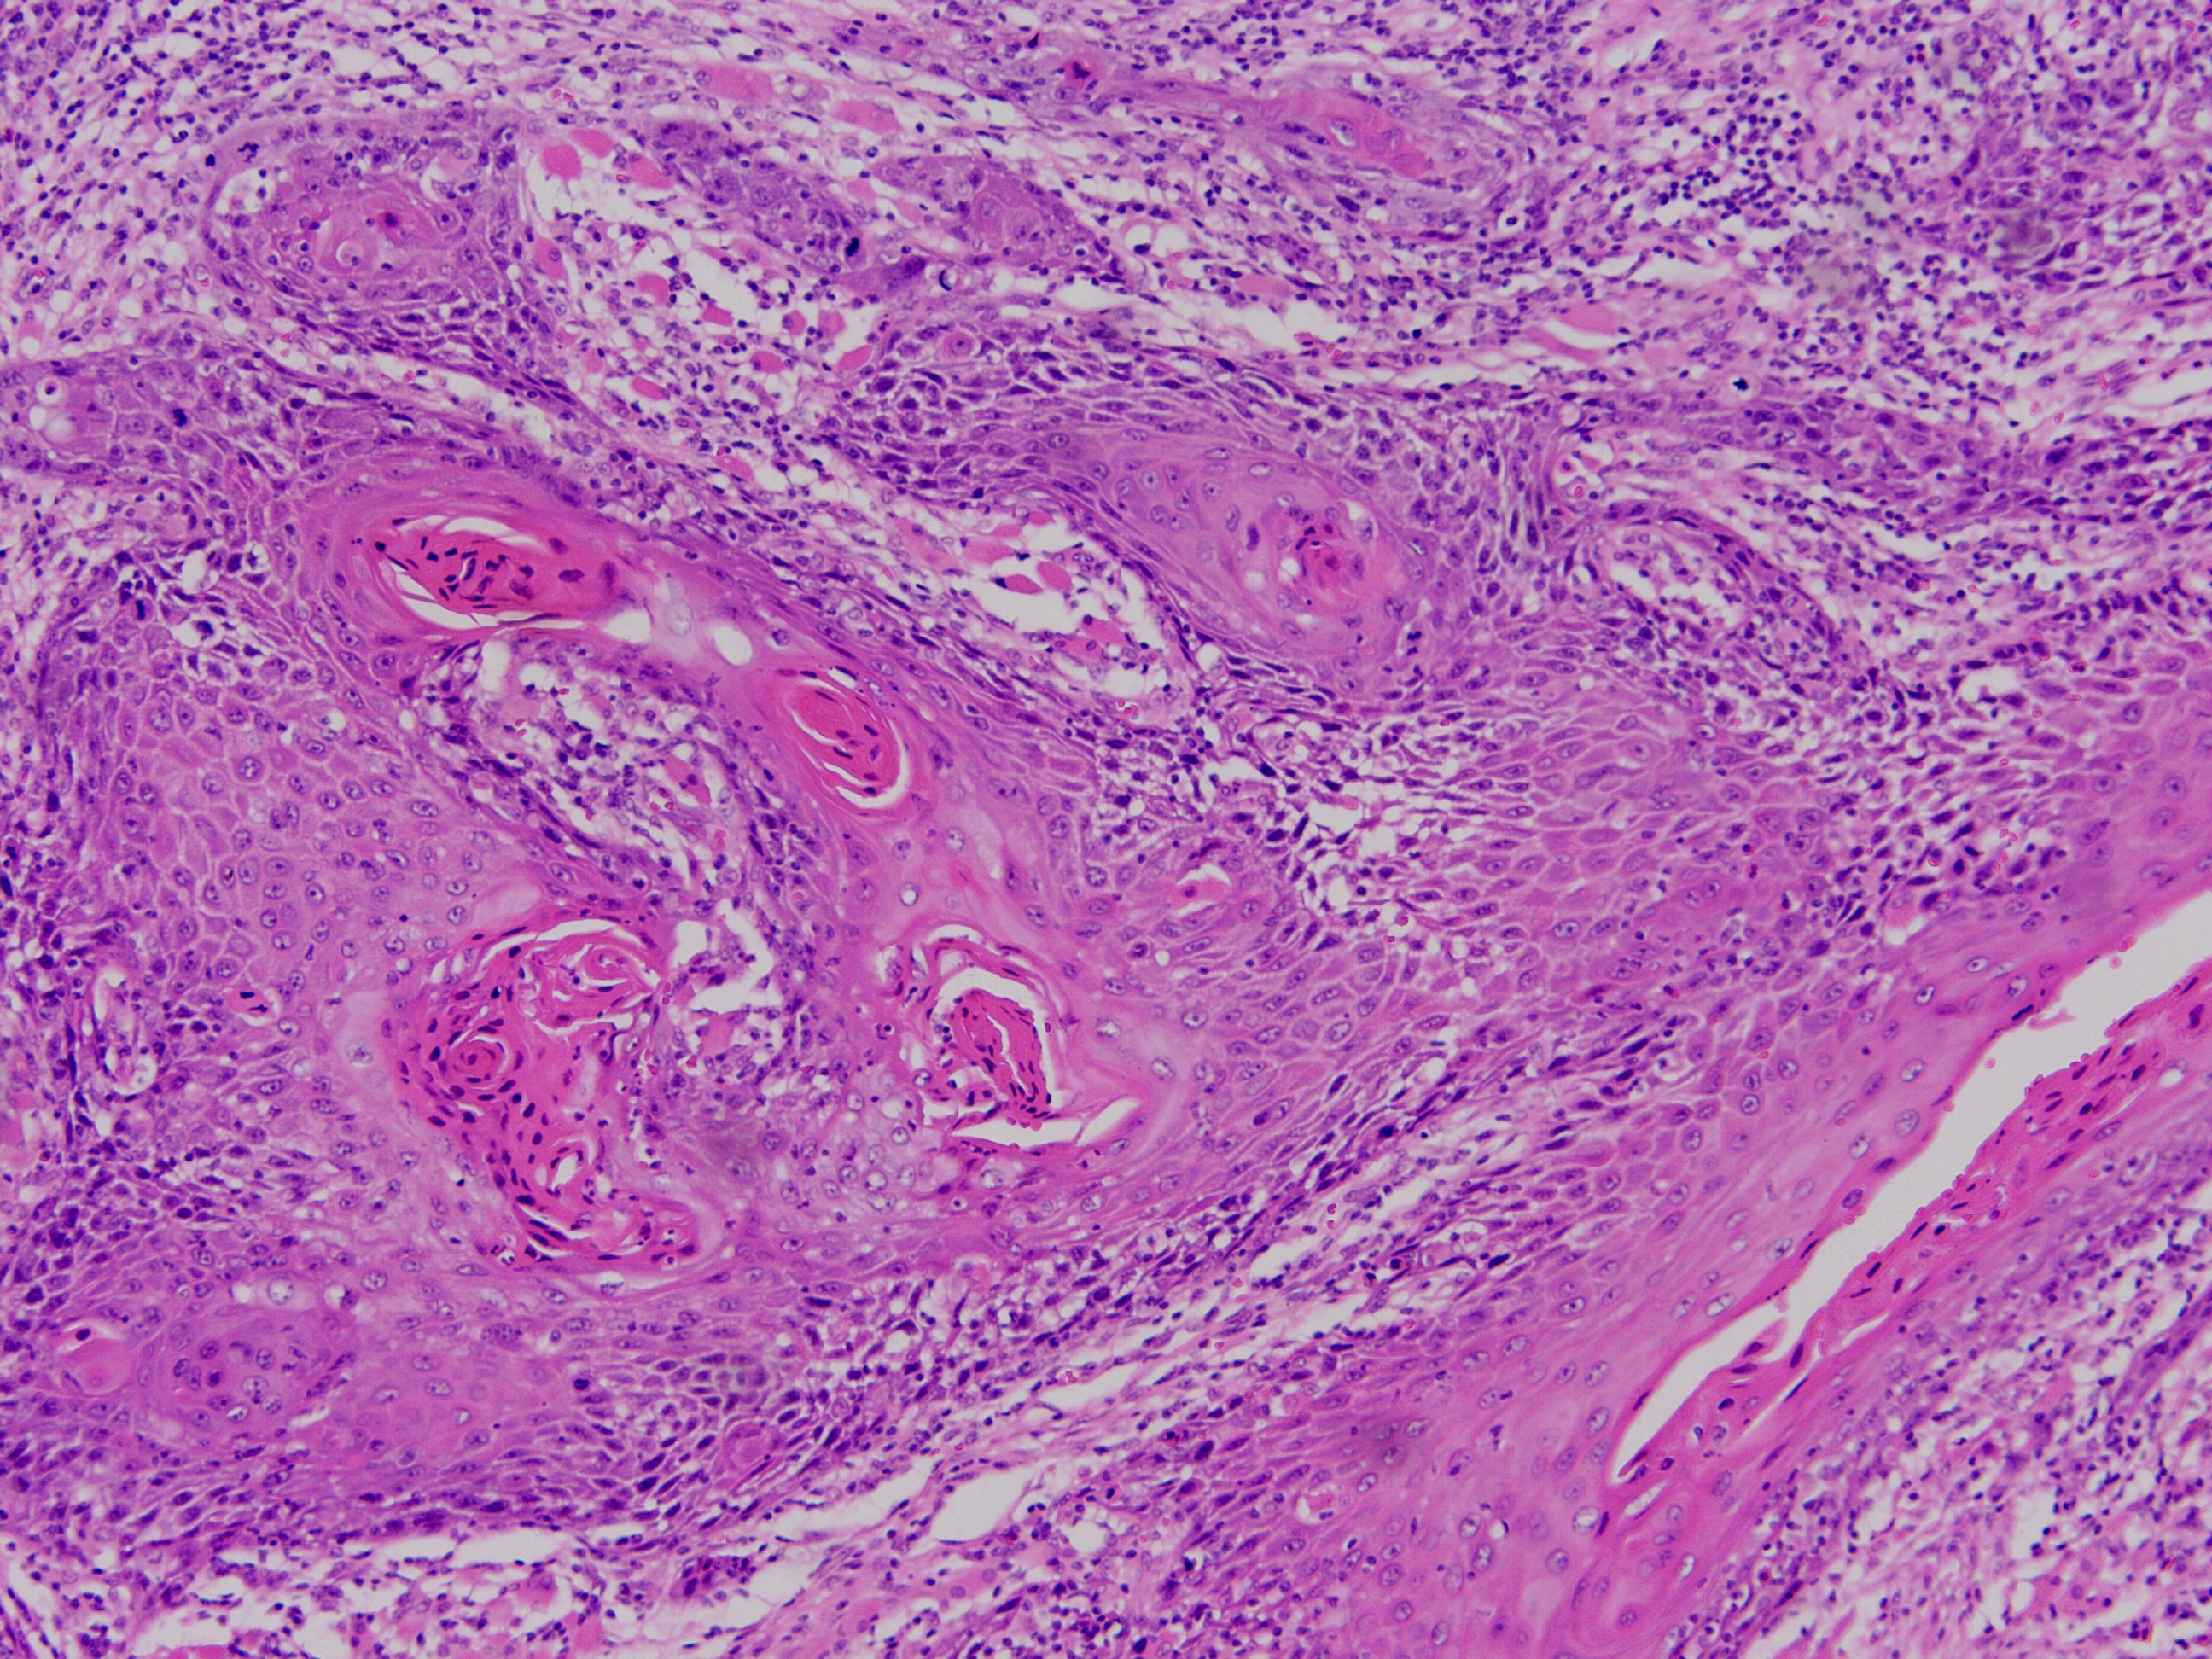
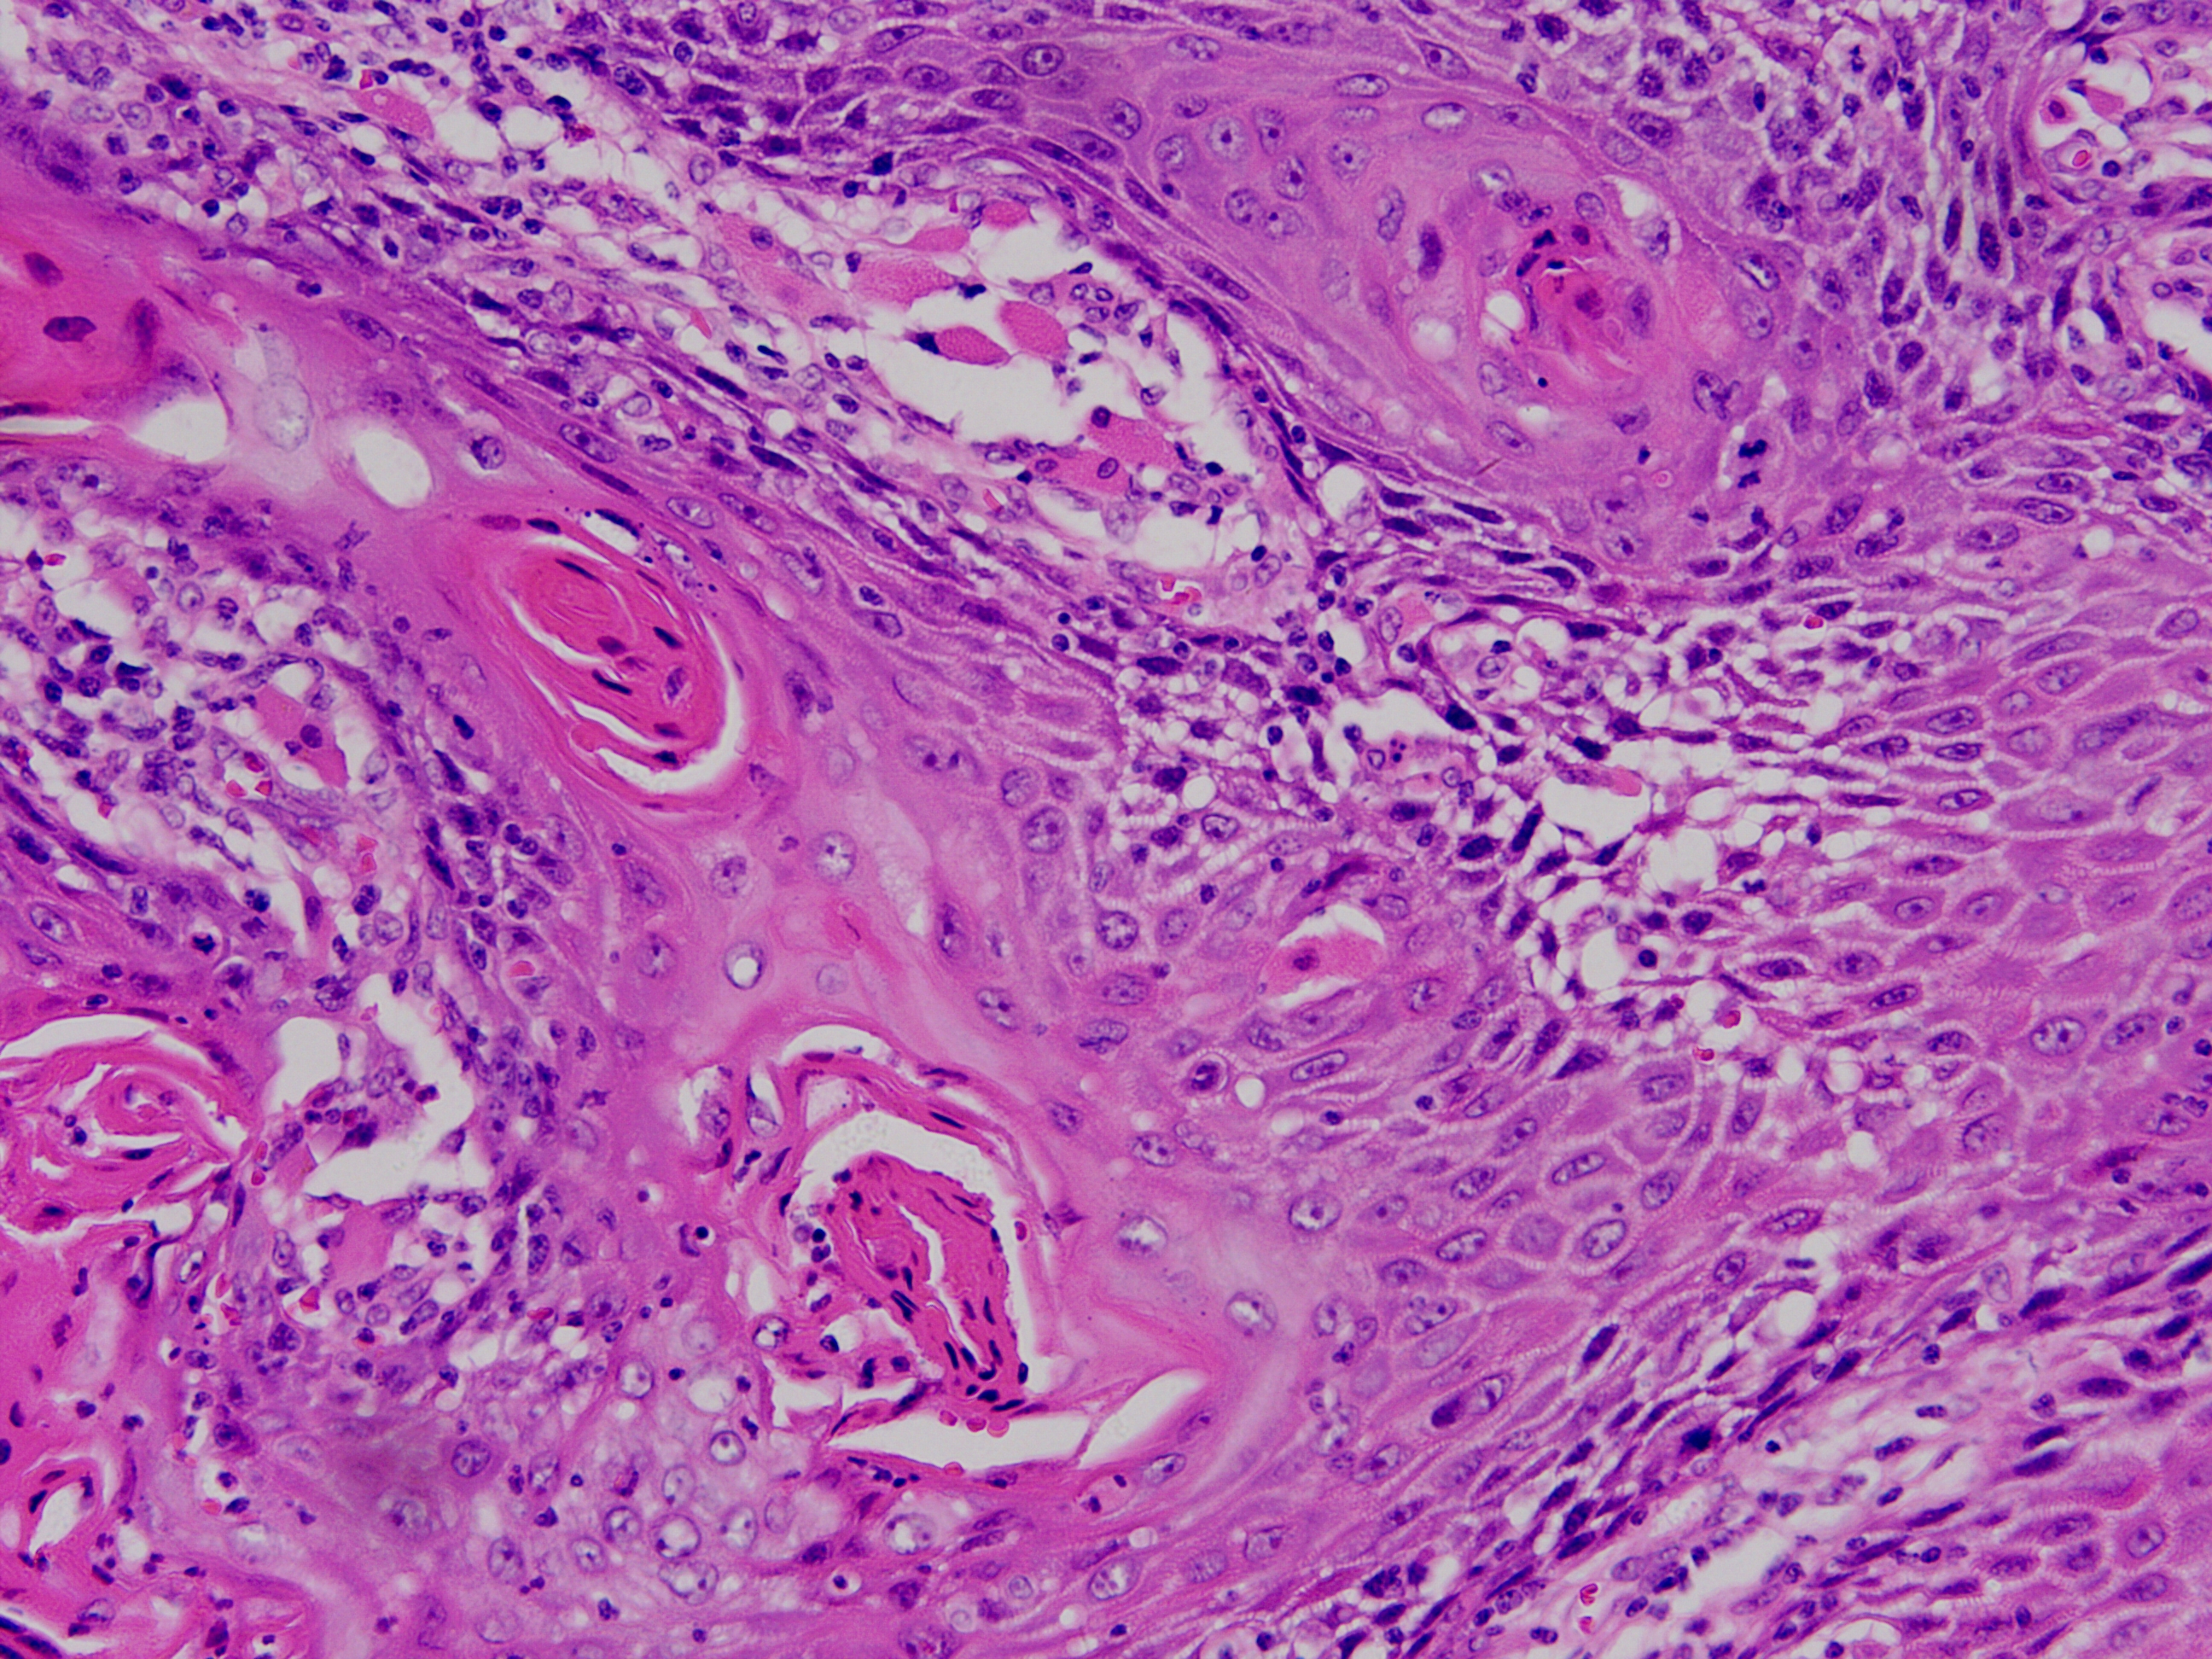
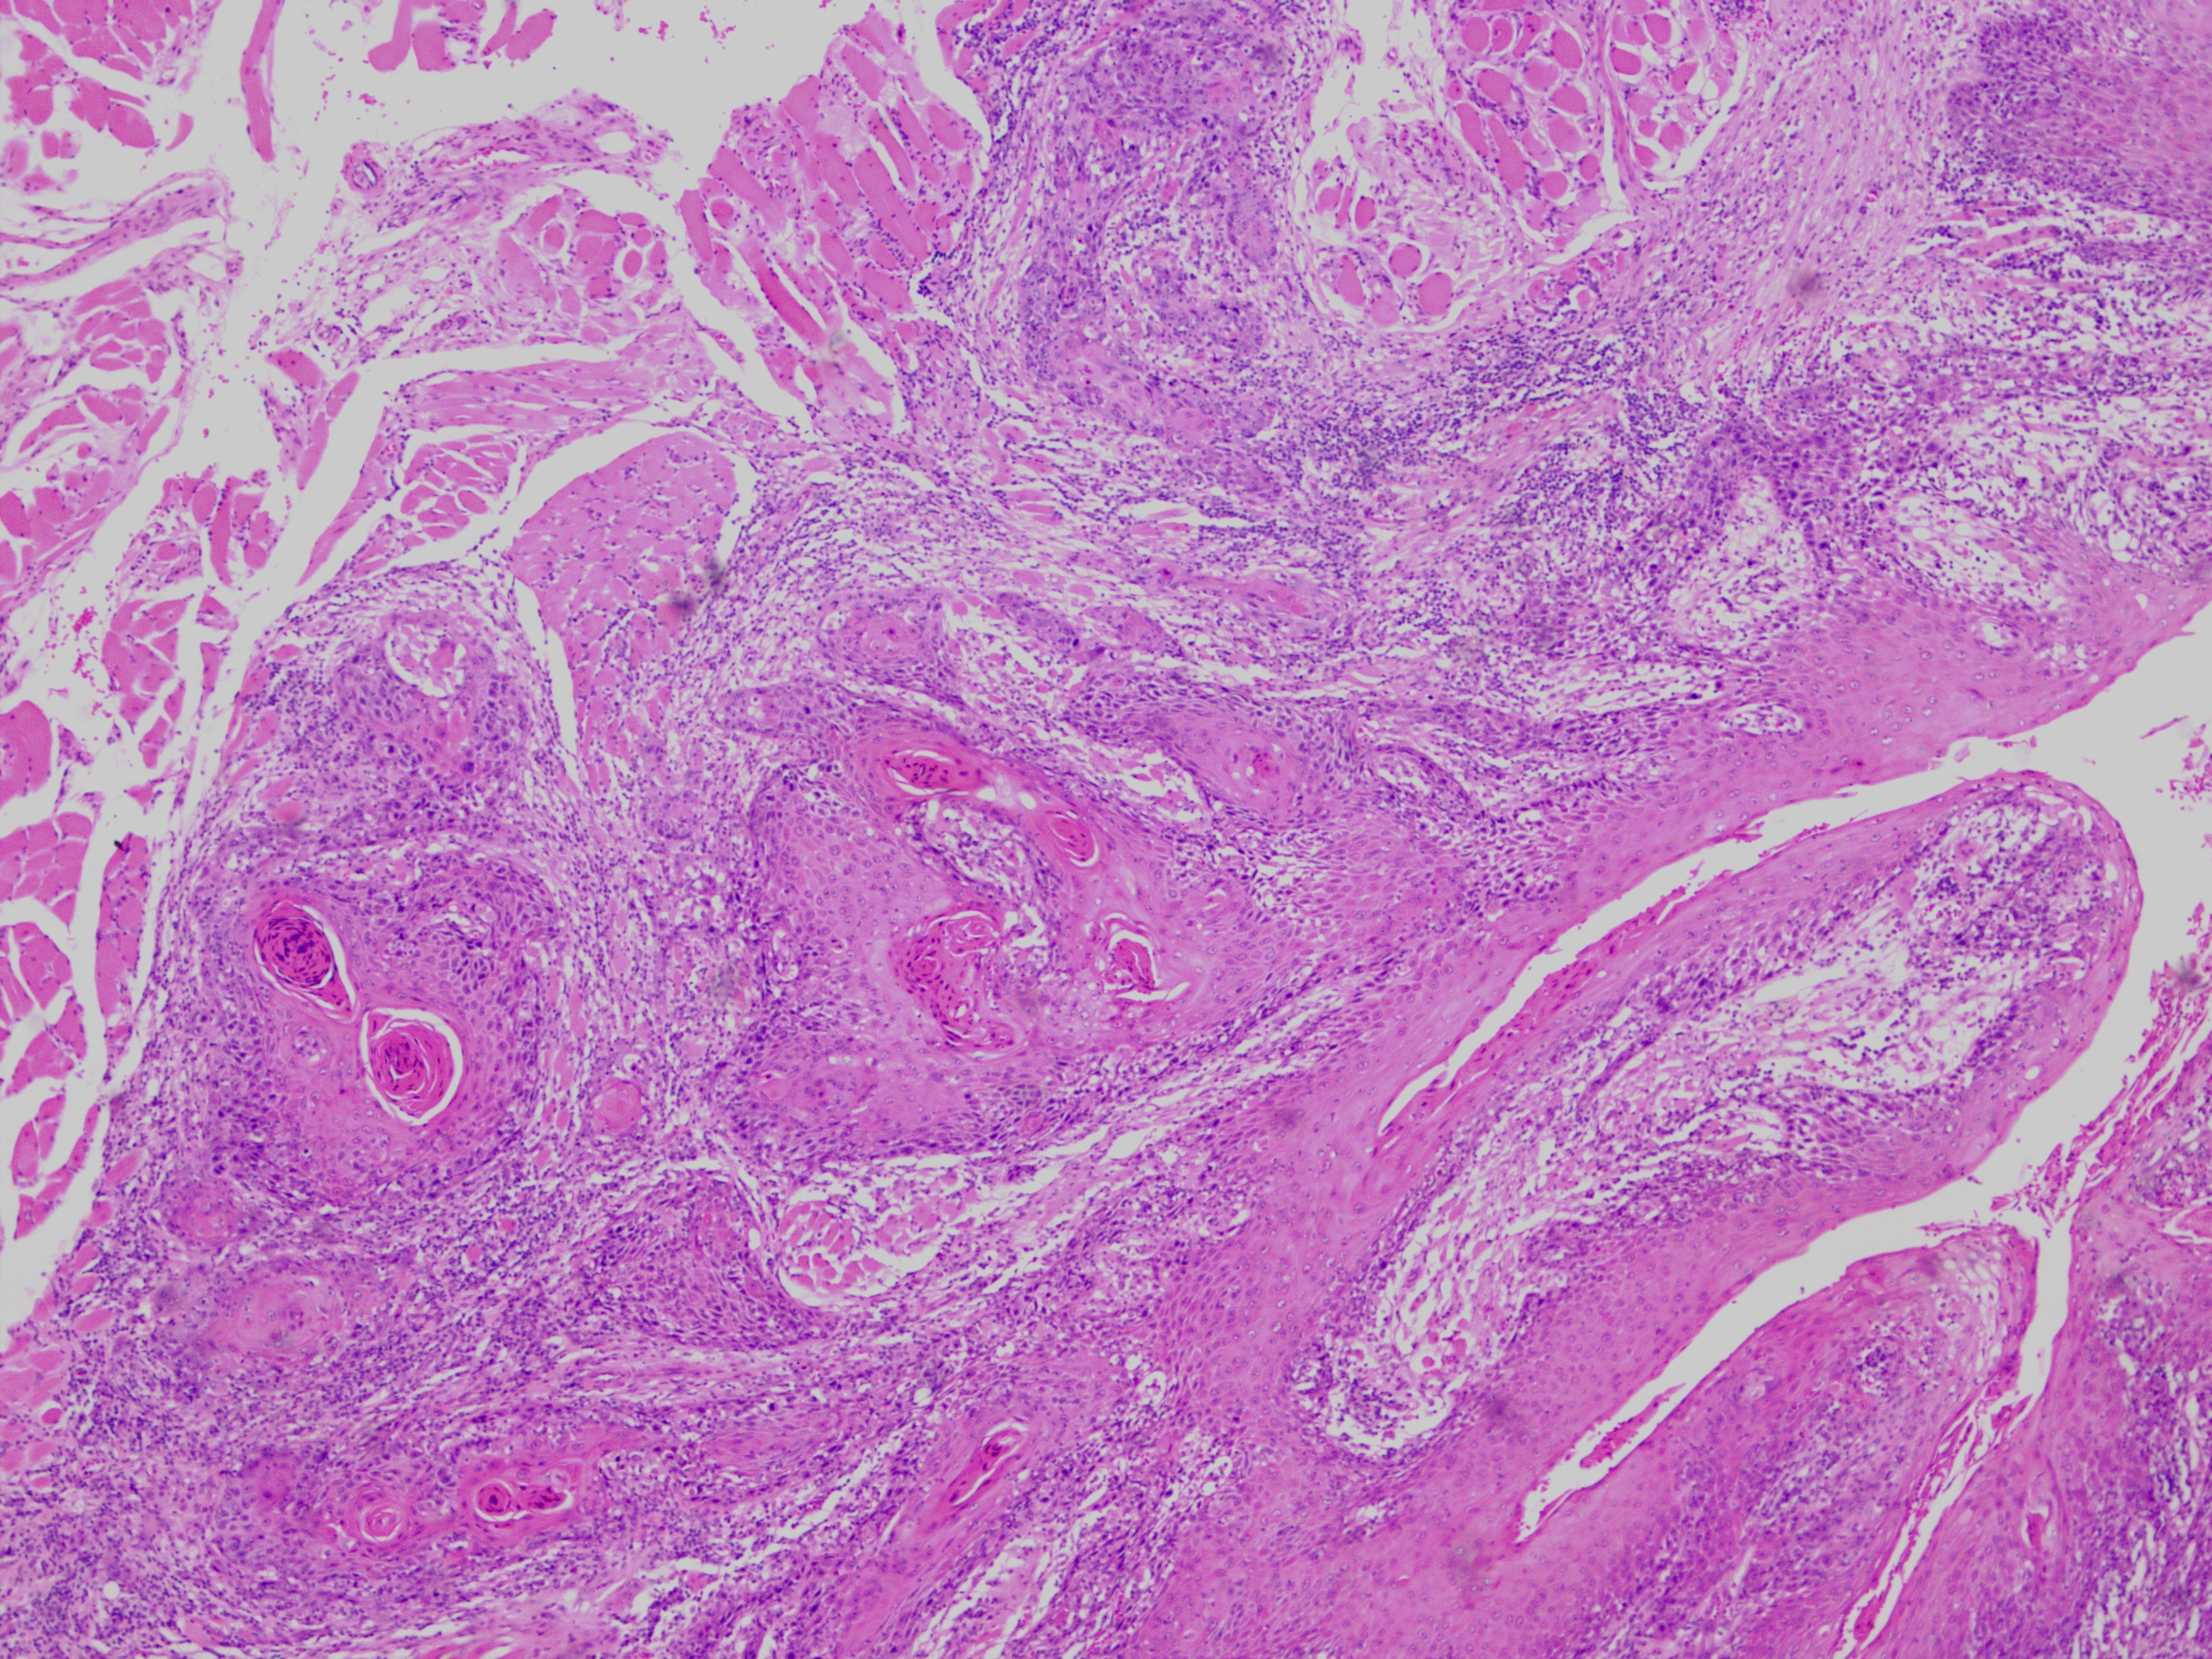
Three microscope photos at ×100, ×200 and ×40, in that order: a lesion removed from the tongue, stained with H&E, showing the core of the tumor.
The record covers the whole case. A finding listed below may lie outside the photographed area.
{"diagnosis": "oral squamous cell carcinoma", "differentiation": "moderately differentiated", "recorded_in_chart": {"perineural_invasion": false, "vascular_invasion": false, "lymph_node_metastasis": true, "surgical_margin": "clear of tumor"}}